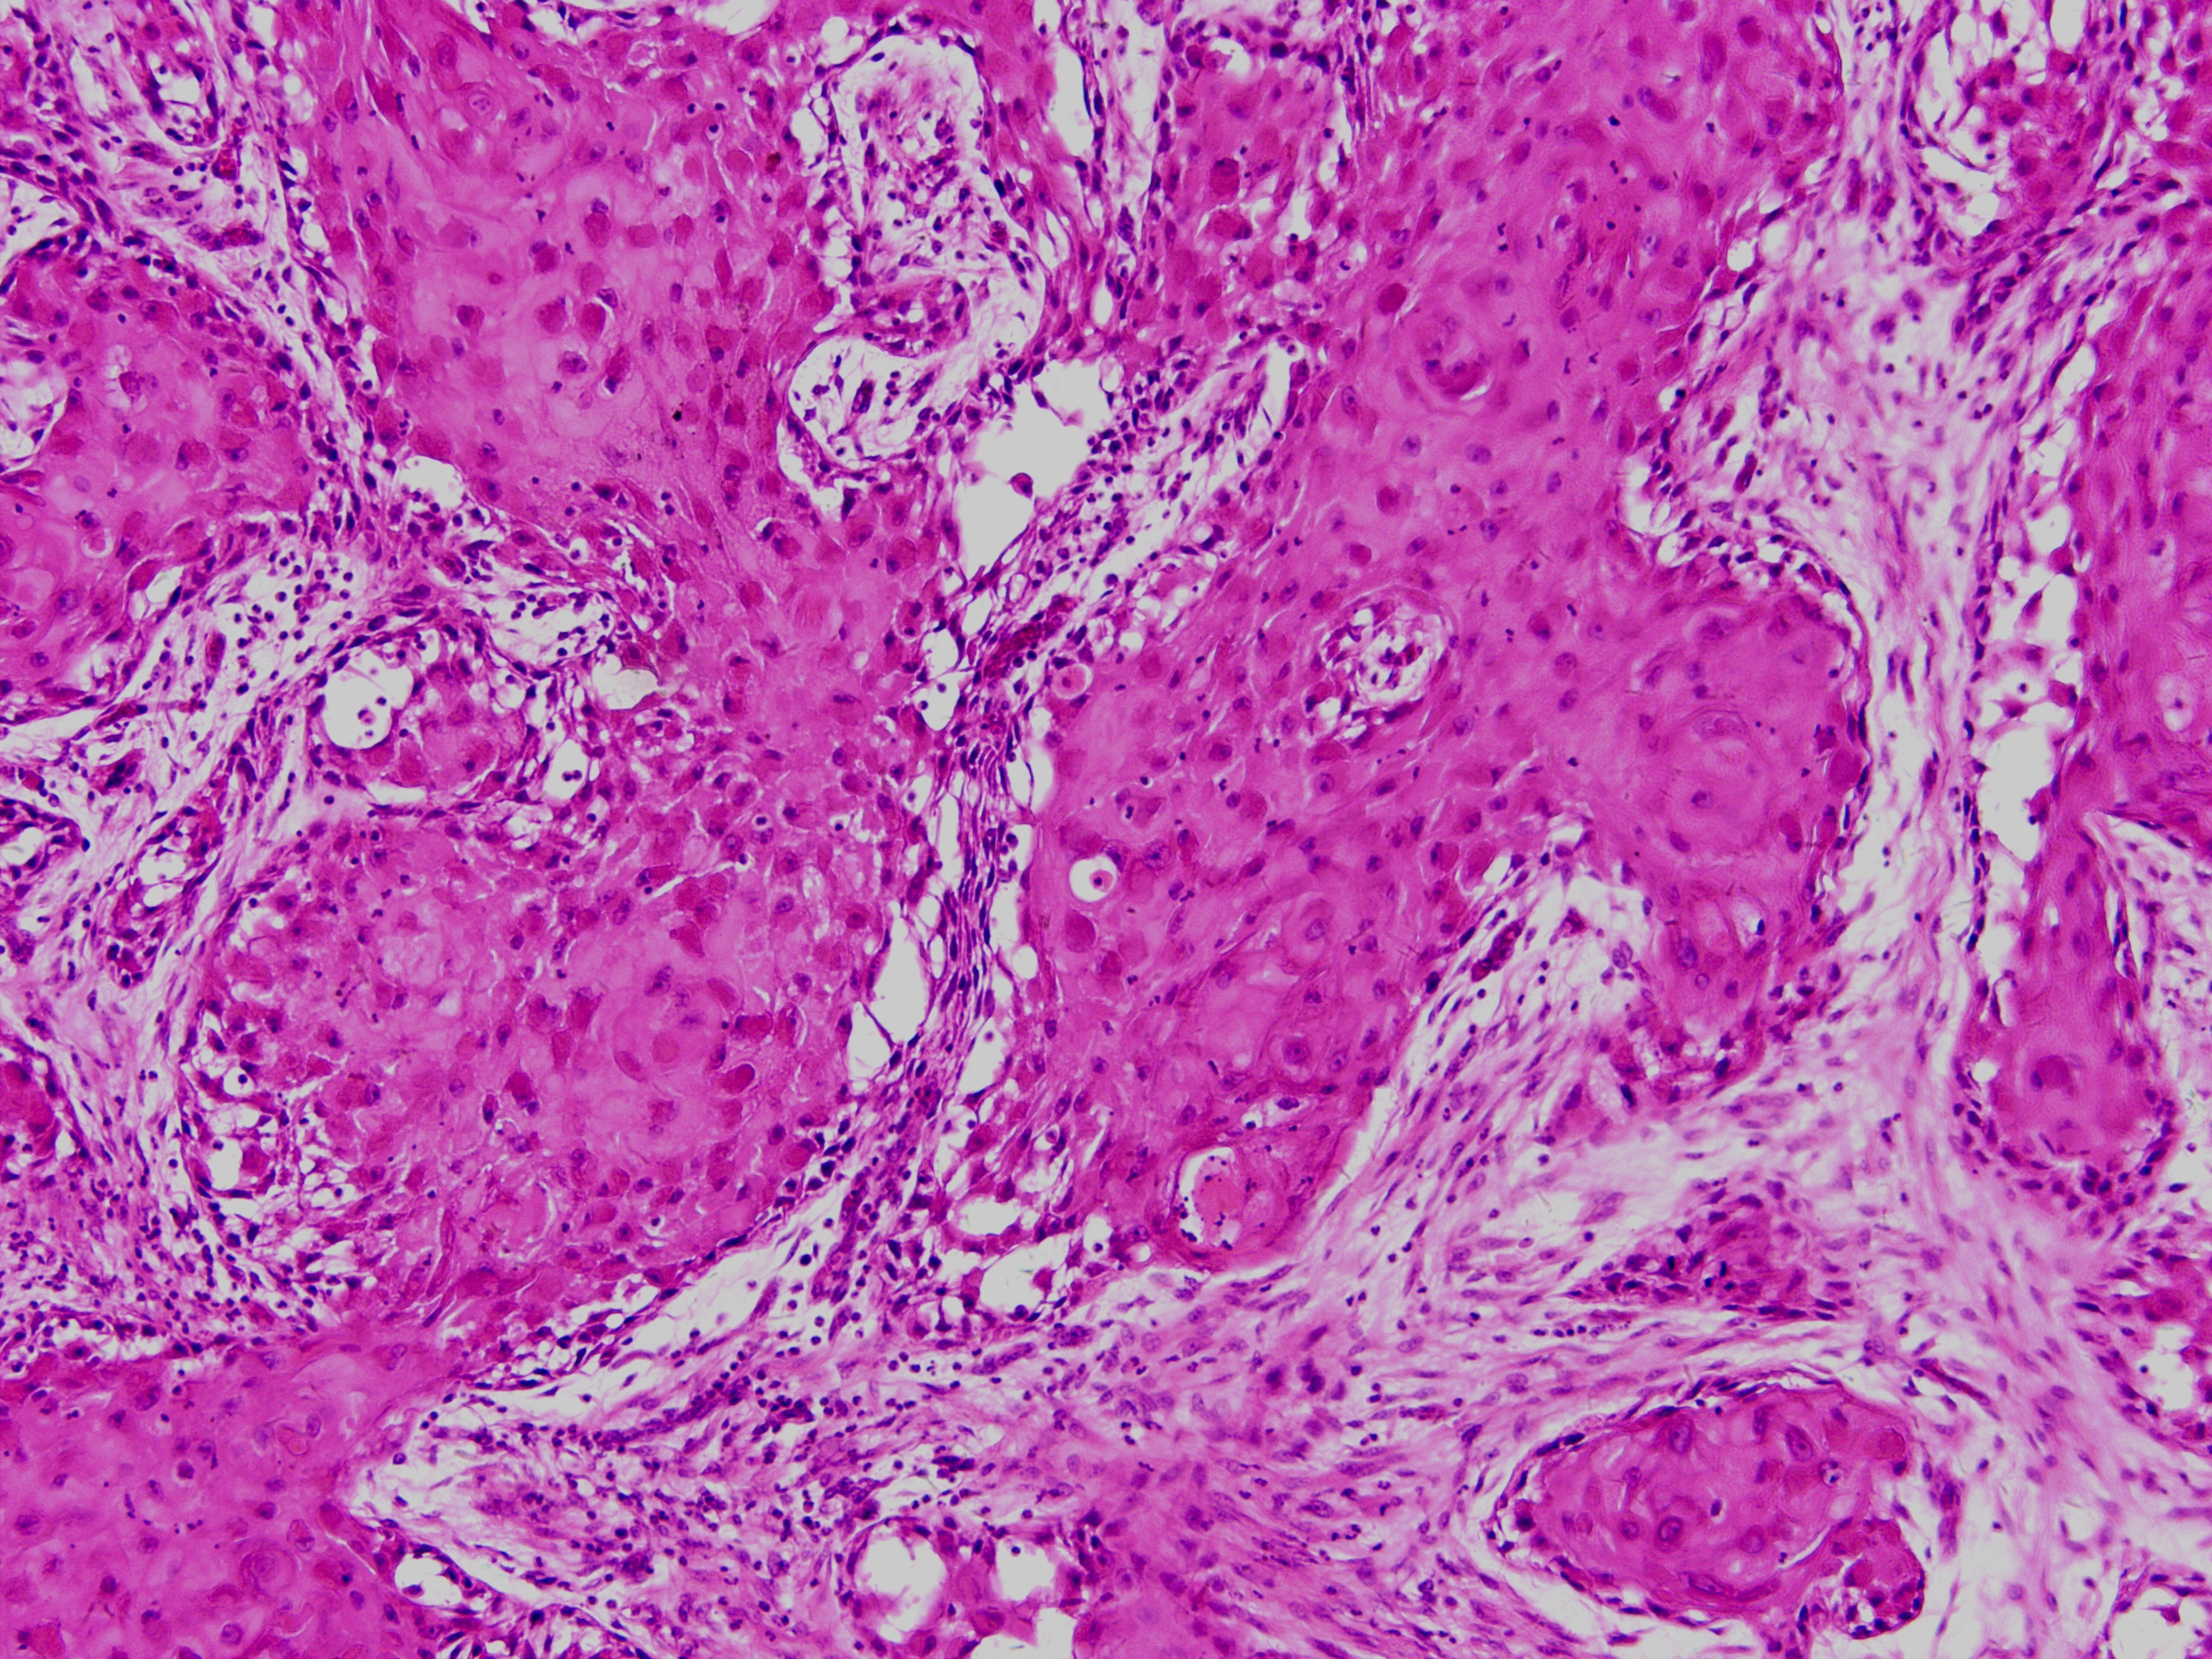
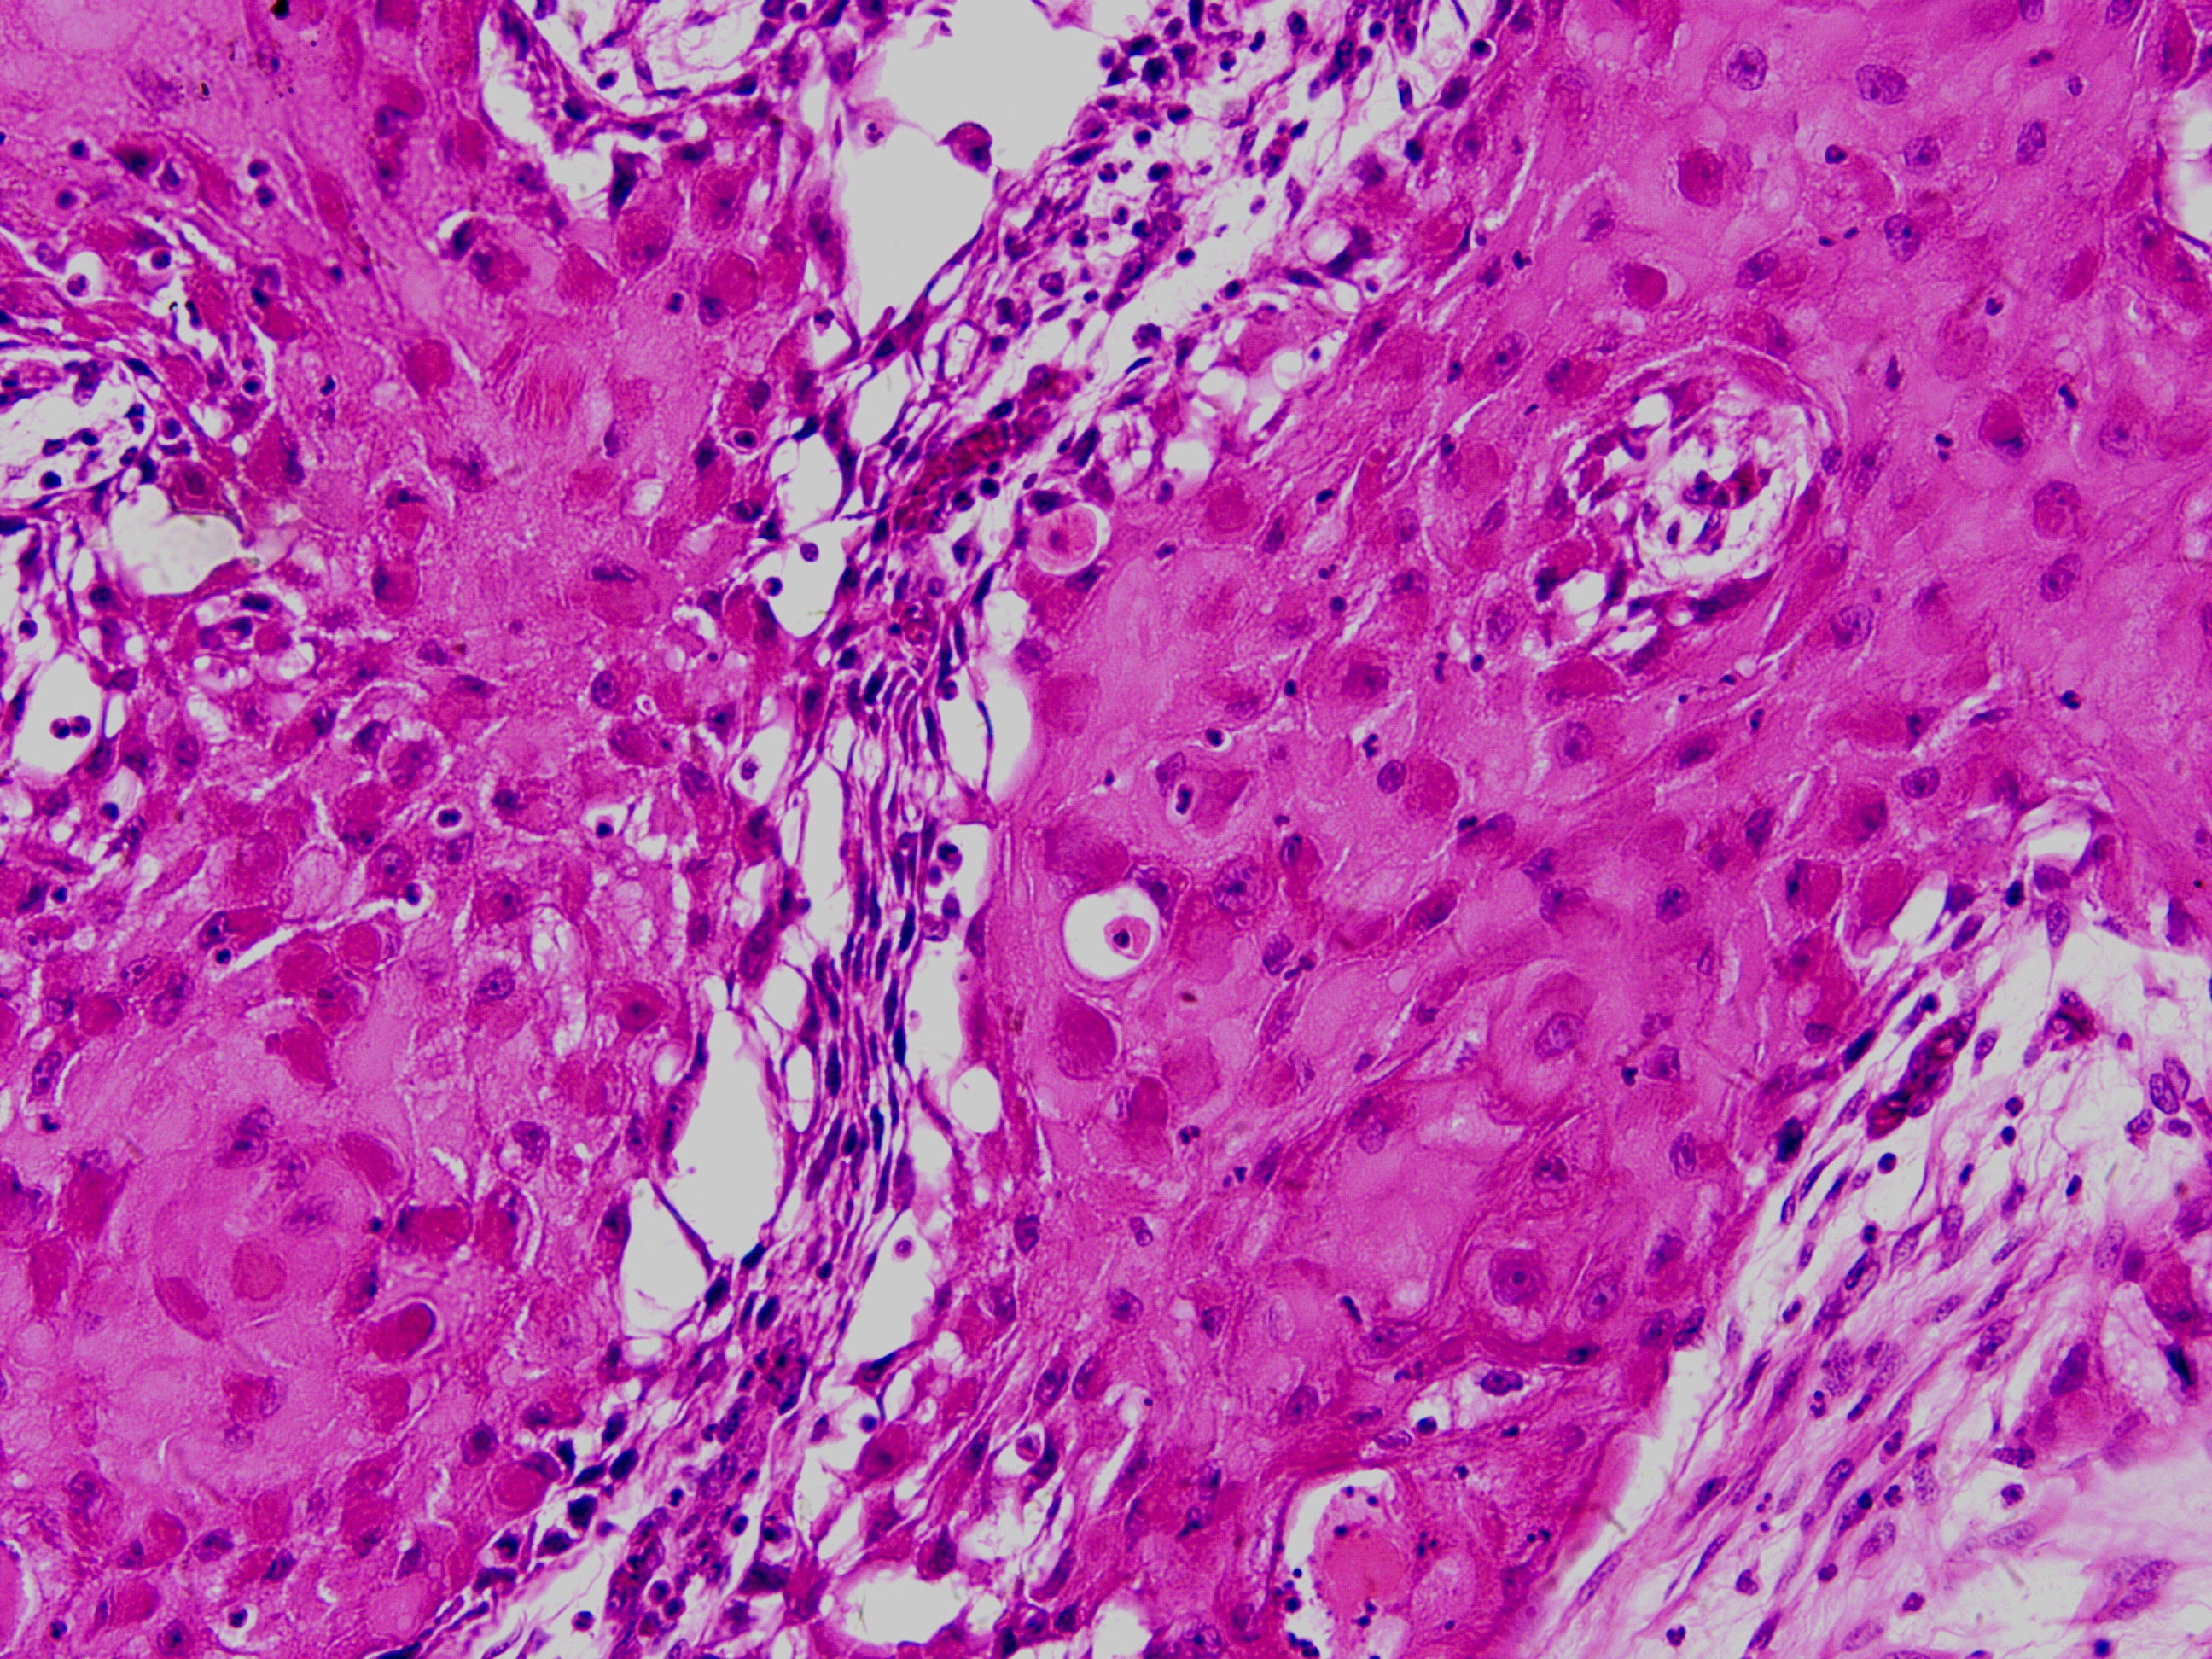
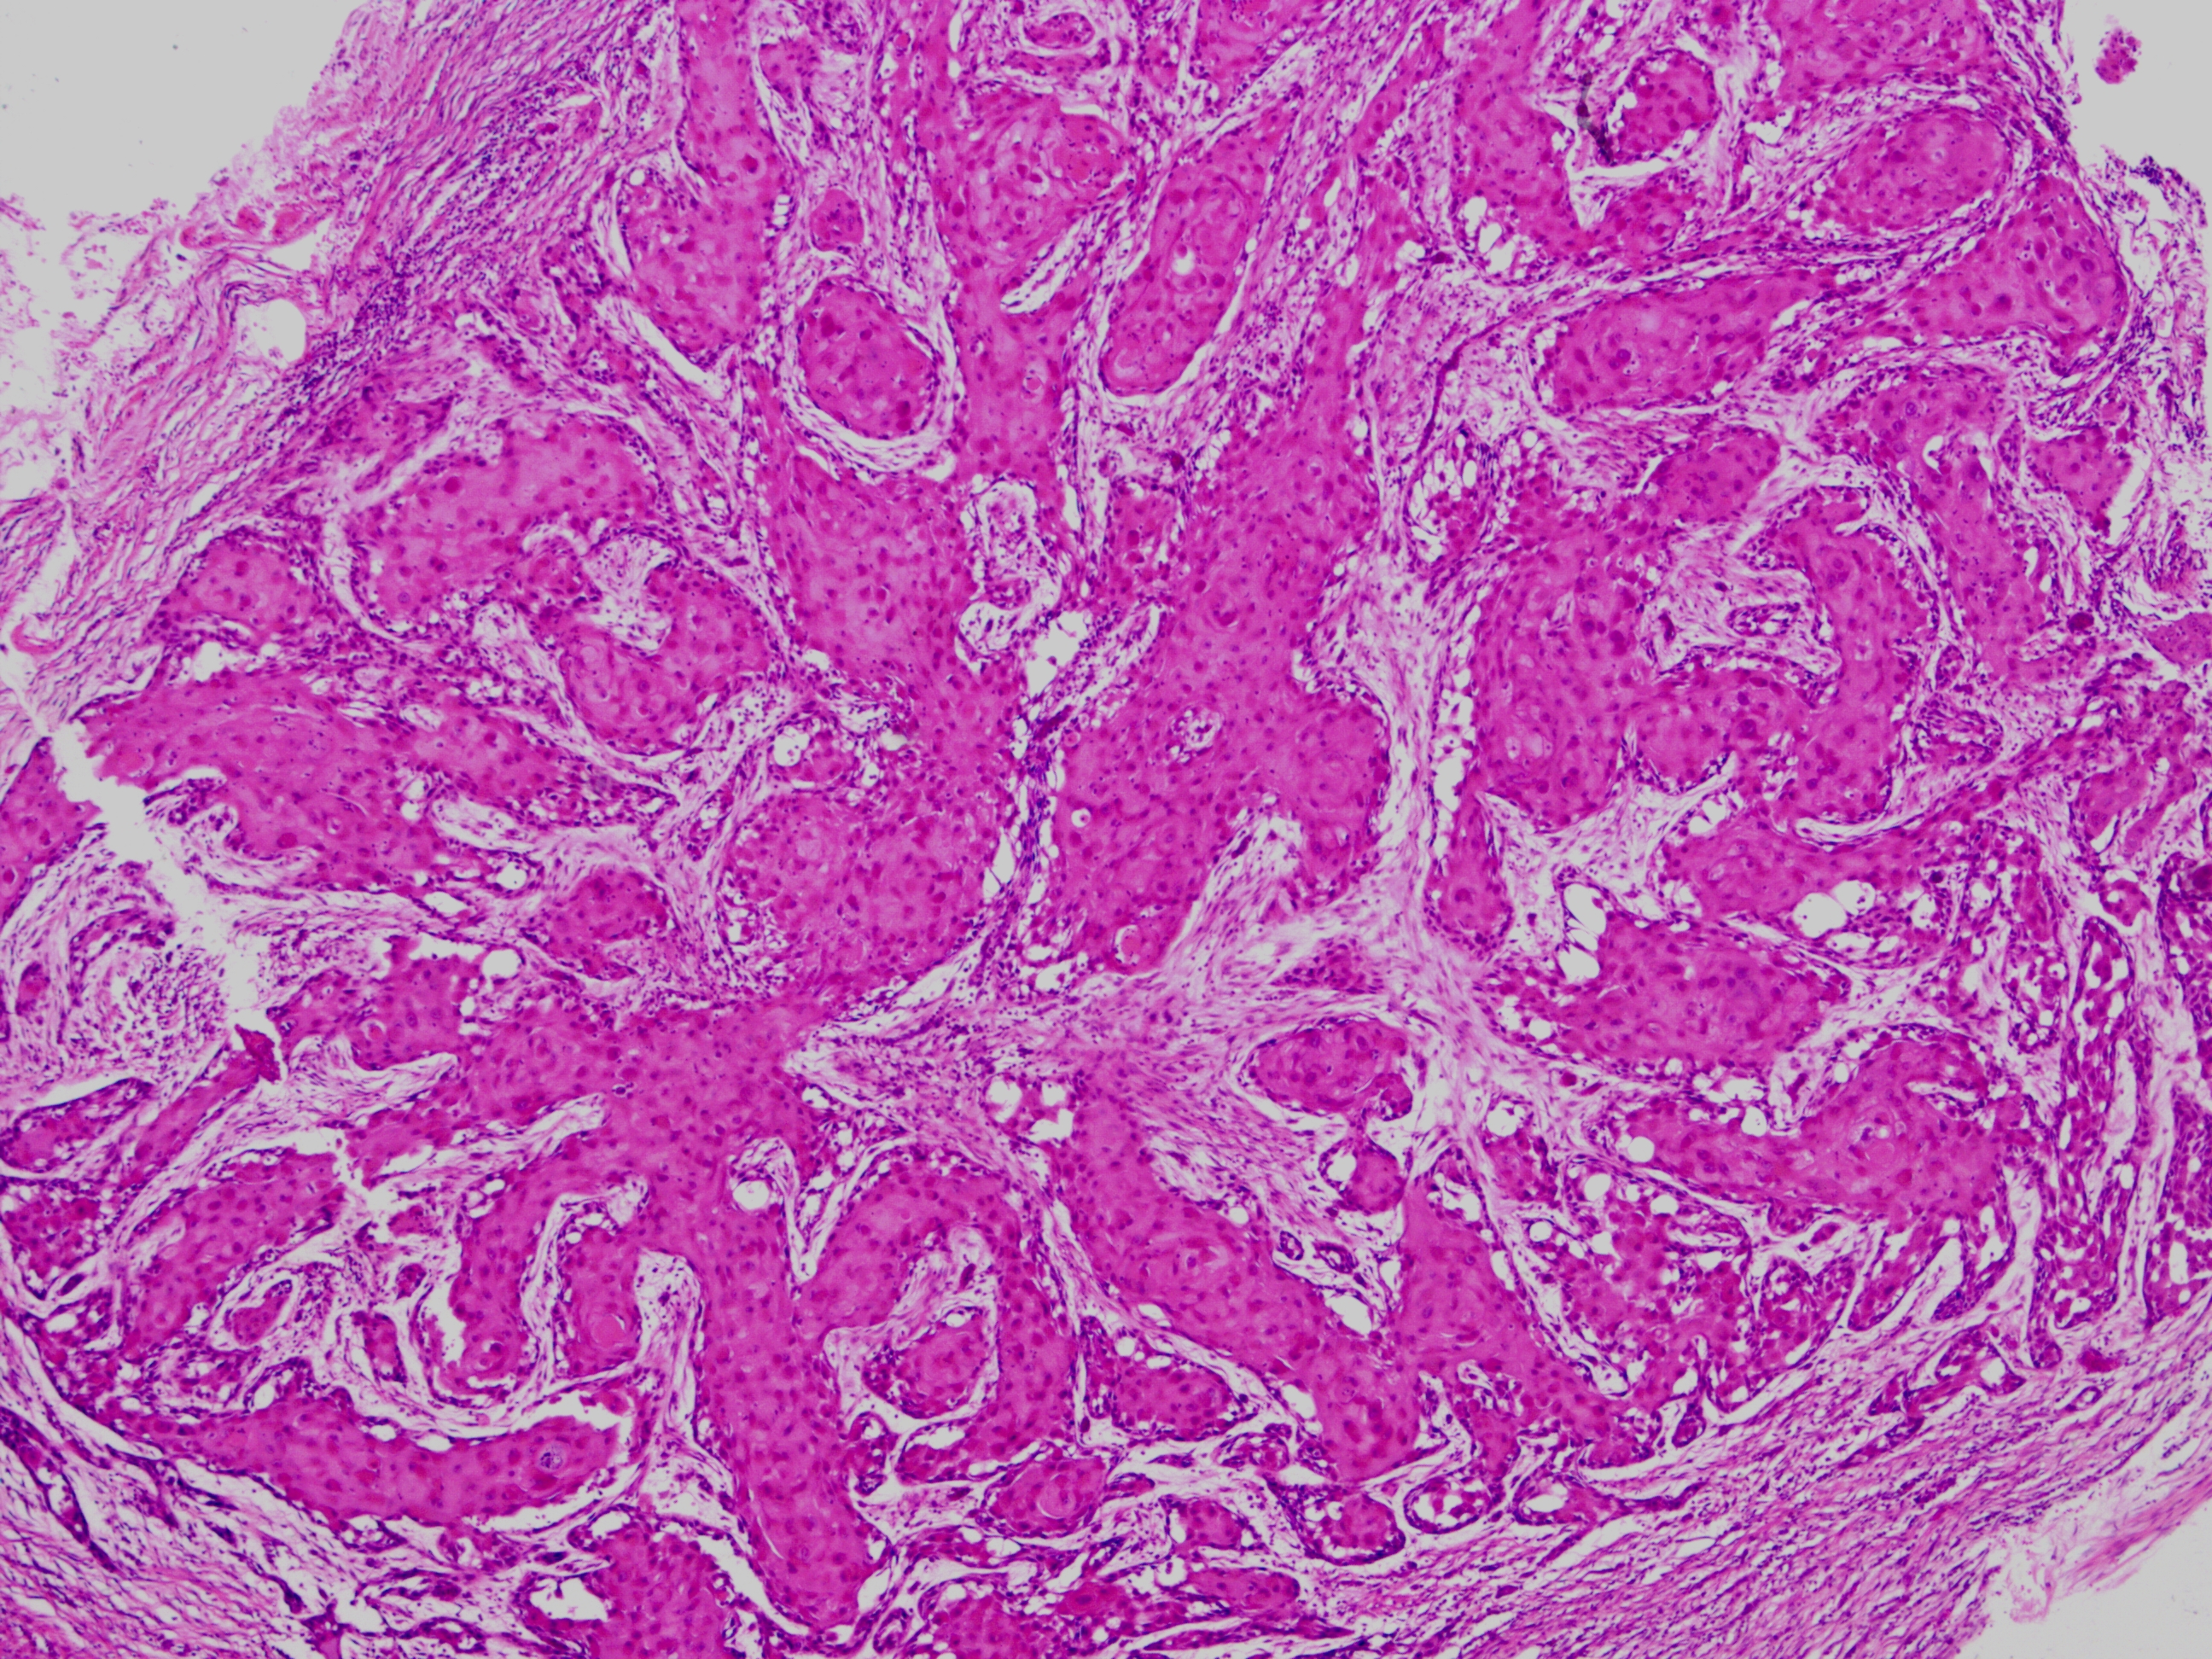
H&E-stained tissue from a patient who had surgery for a lesion of the gingiva or jaw. The photos show the tumor at ×100, ×200 and ×40, in that order.
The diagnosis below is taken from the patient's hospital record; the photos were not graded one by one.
The patient's tumor was reported as squamous cell carcinoma, well differentiated.